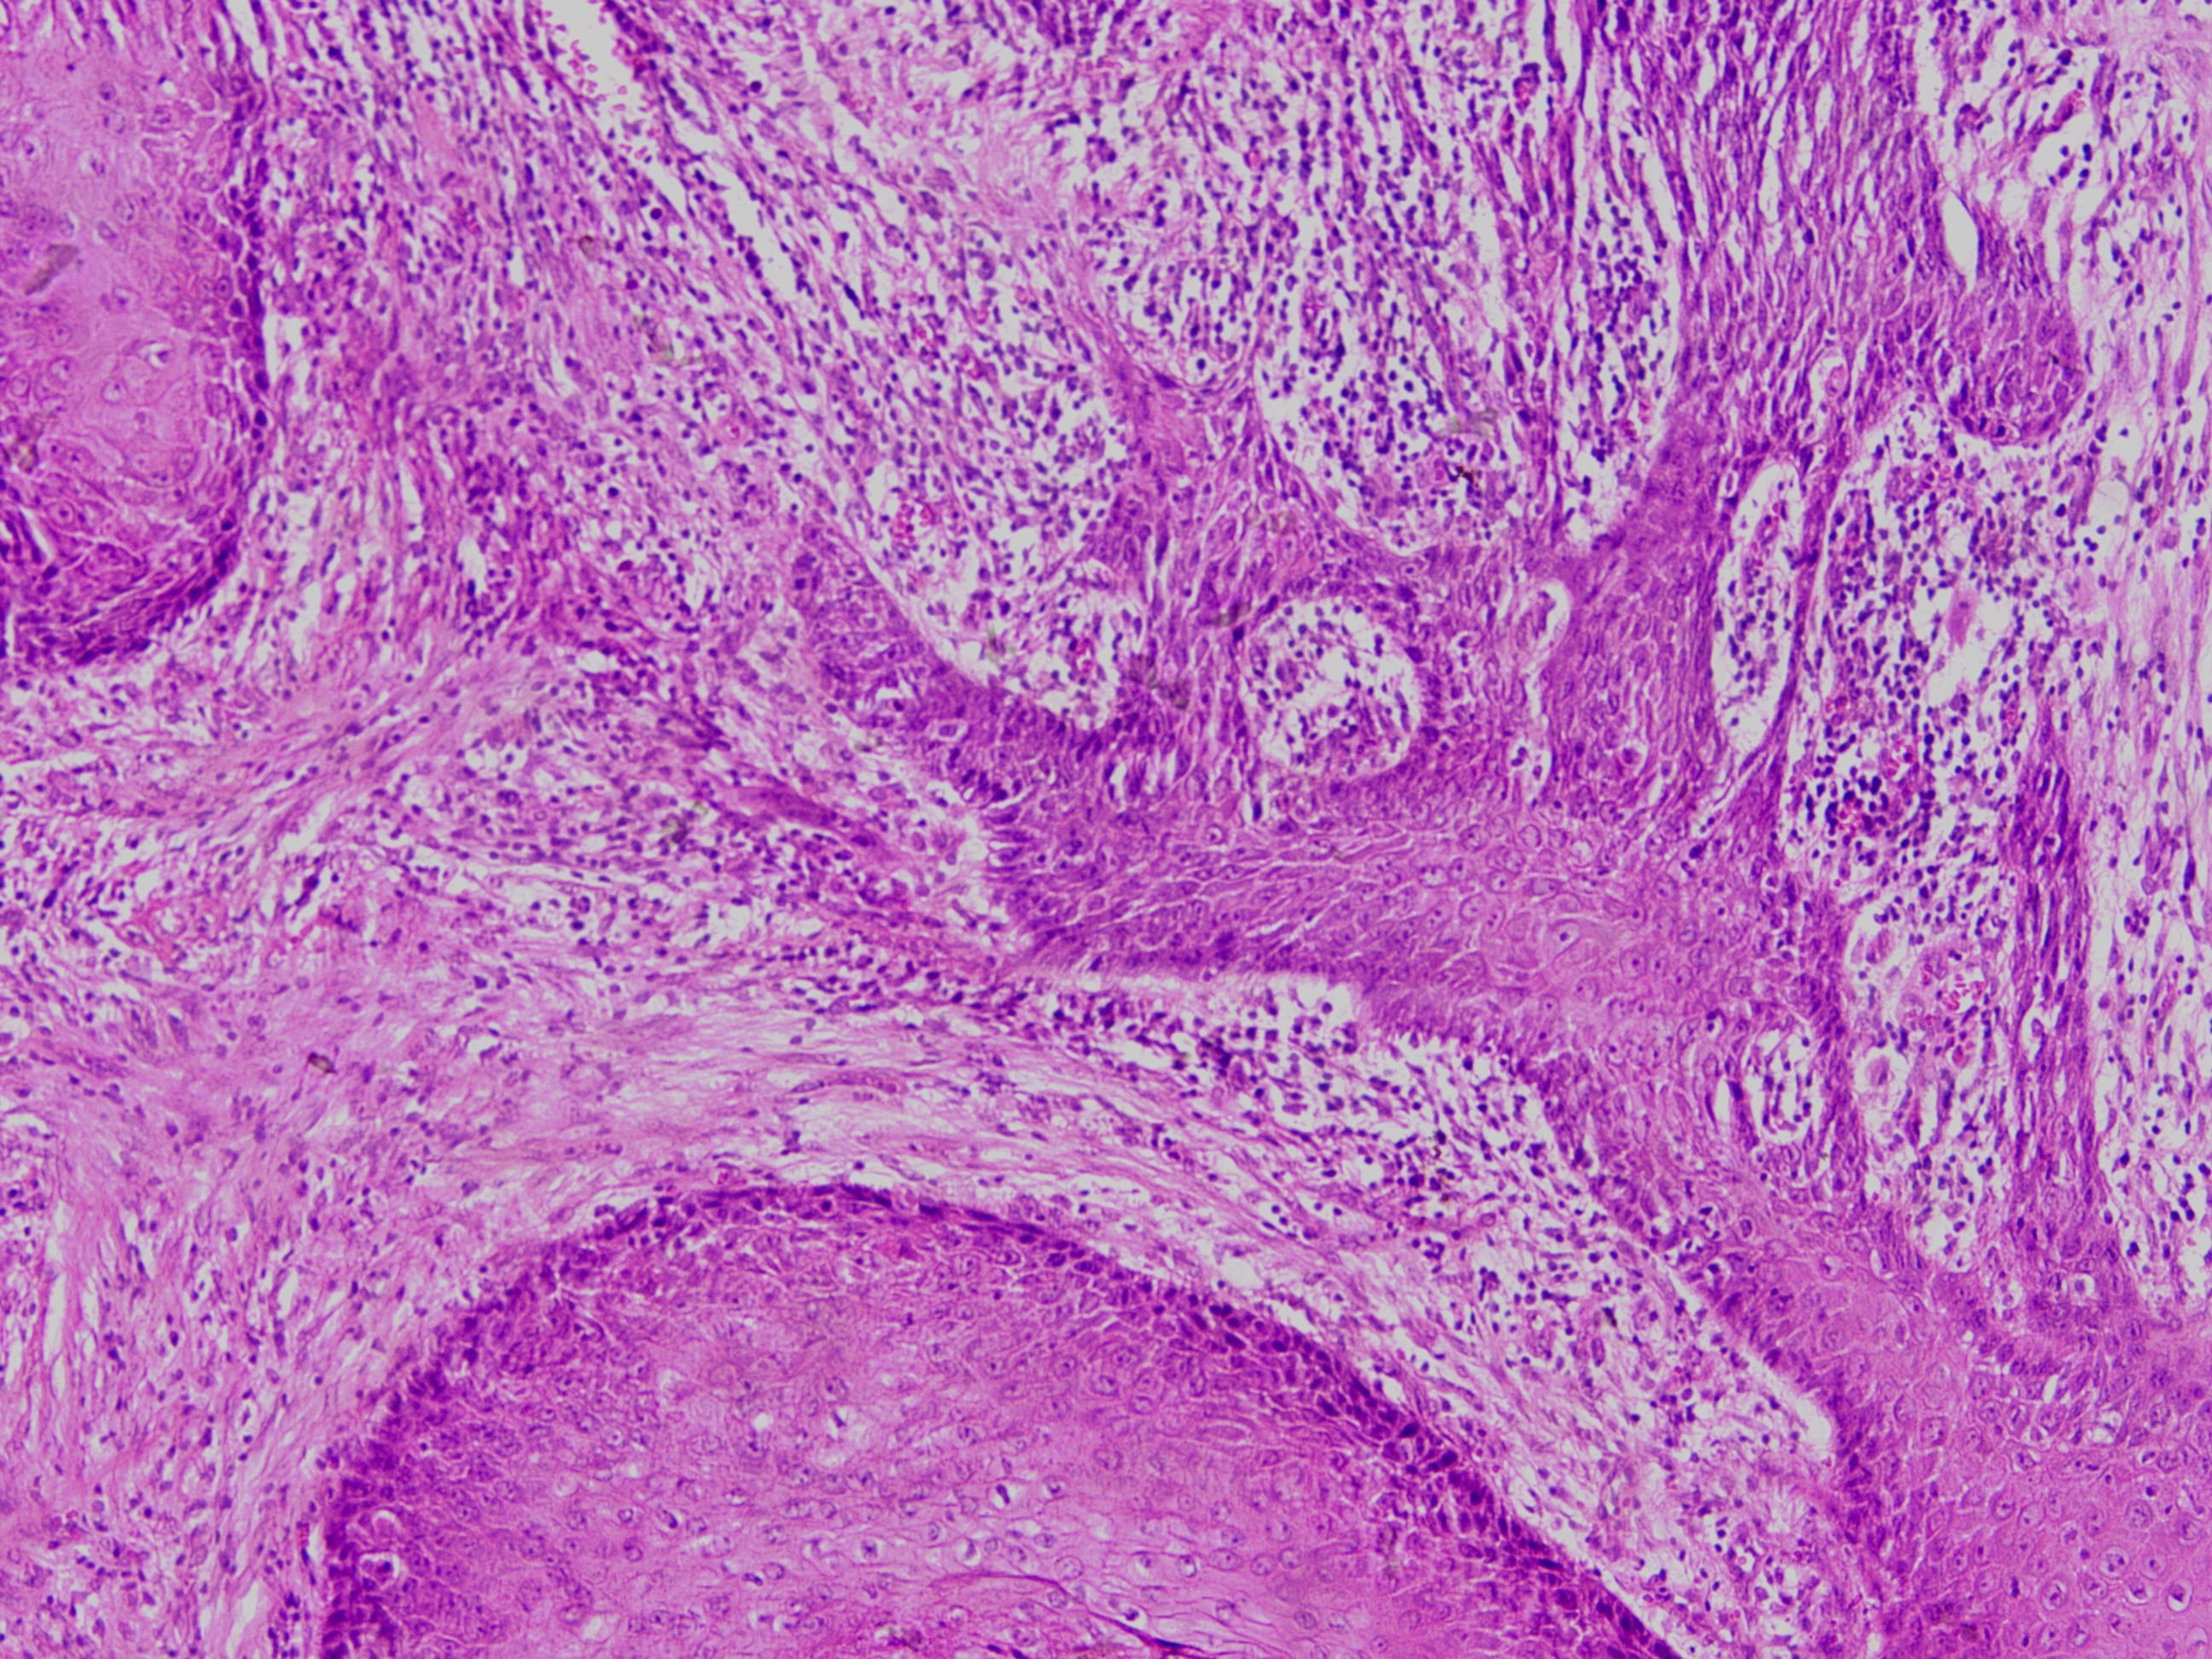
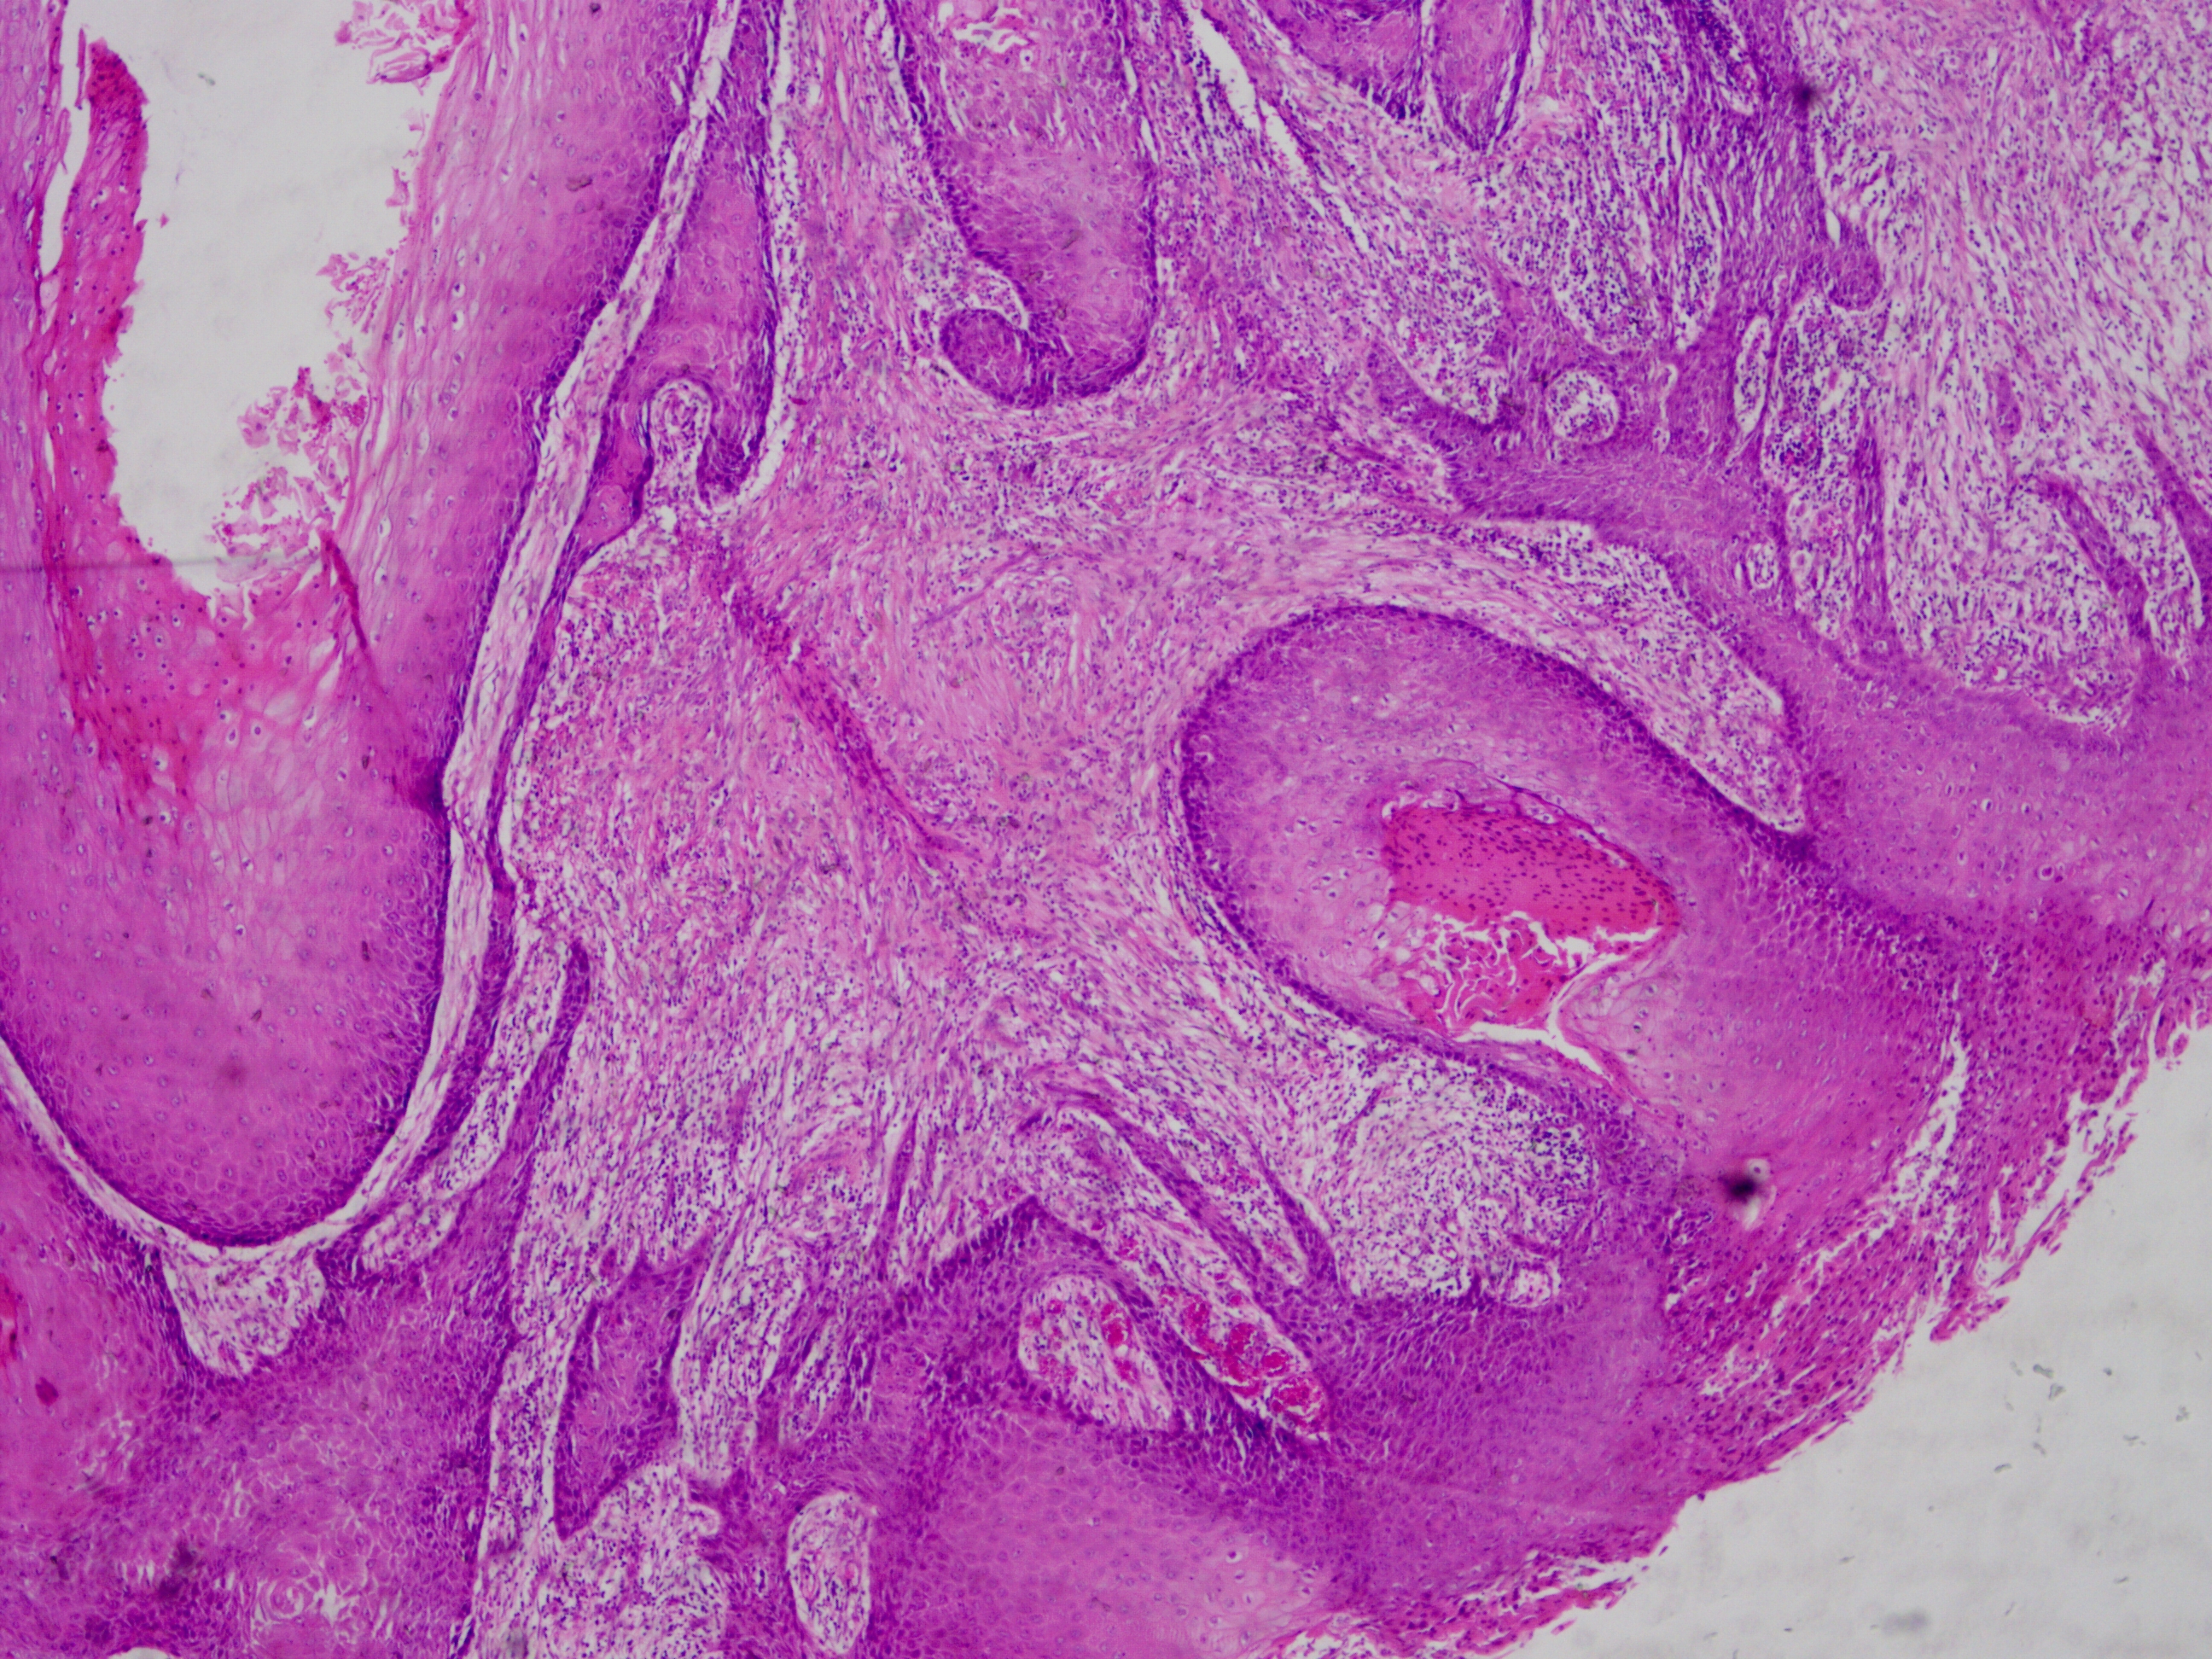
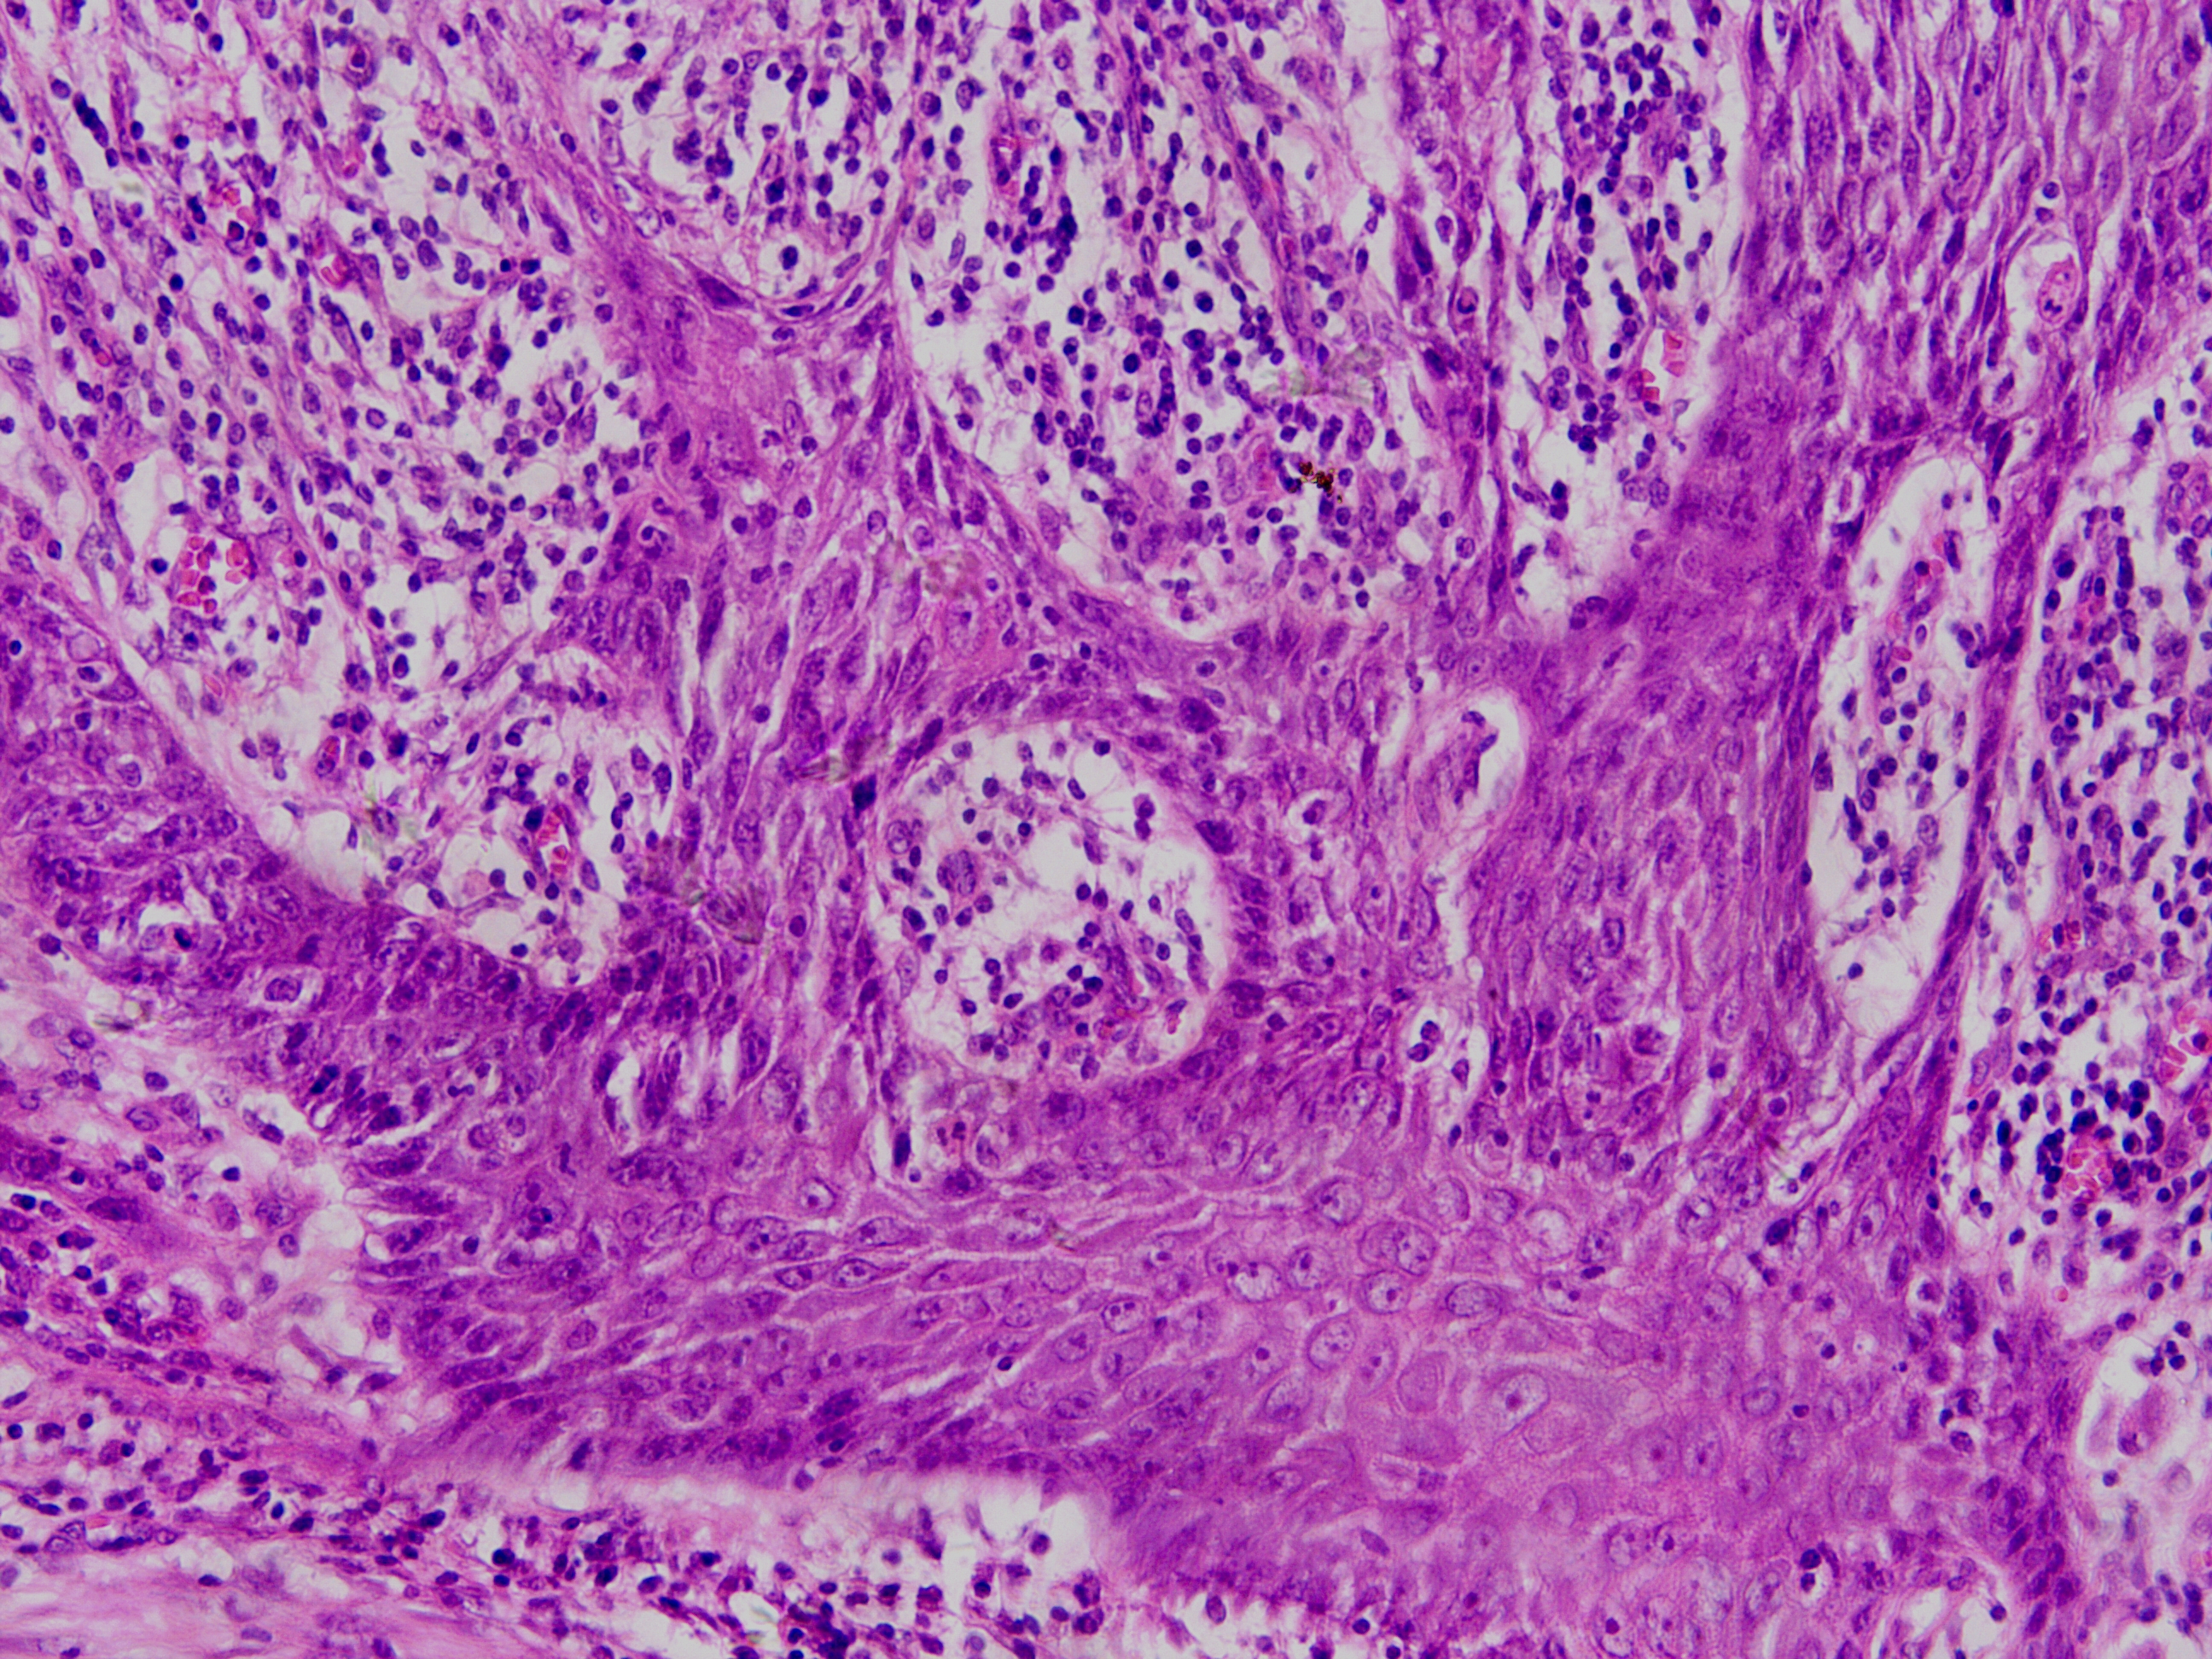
Hematoxylin and eosin section from the gingiva or jaw, with the tumor core photographed through the microscope at ×100, ×40 and ×200, in that order.
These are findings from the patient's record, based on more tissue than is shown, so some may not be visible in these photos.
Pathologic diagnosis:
Well differentiated squamous cell carcinoma of the gingiva or jaw.
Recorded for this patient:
There is no record of perineural invasion (PNI), intravascular tumor emboli or regional lymph node metastasis. The resection margin was negative.